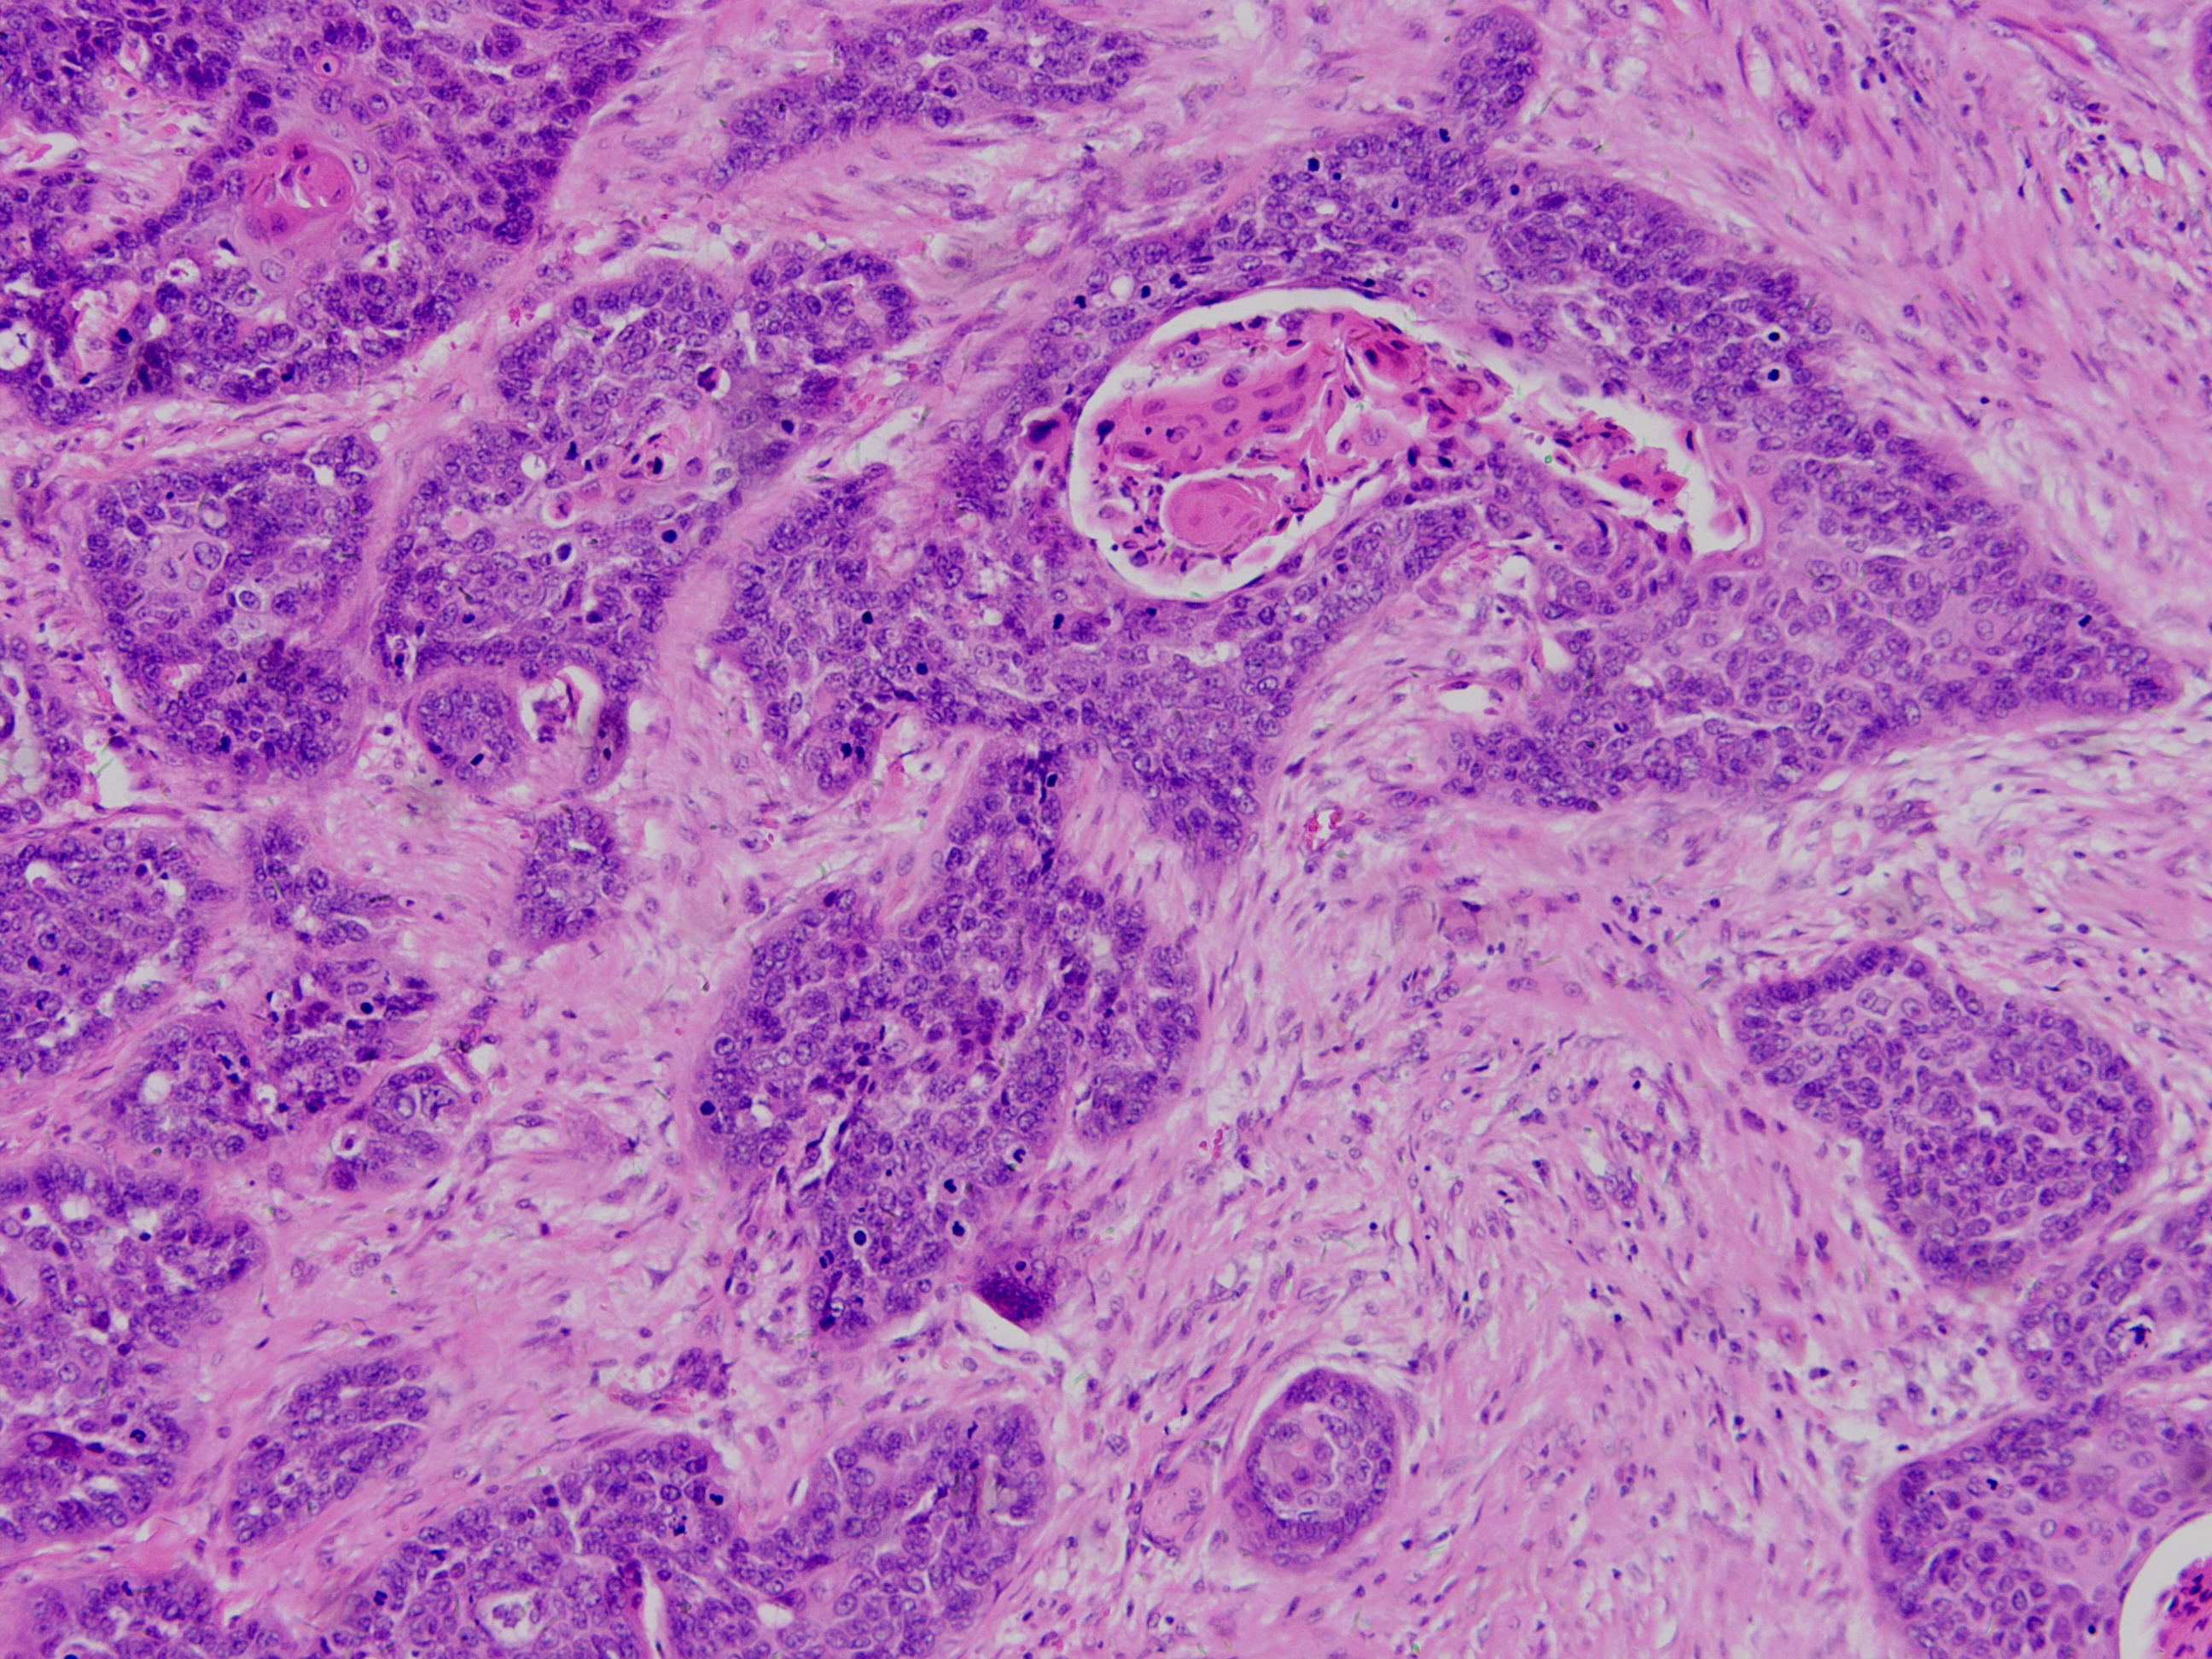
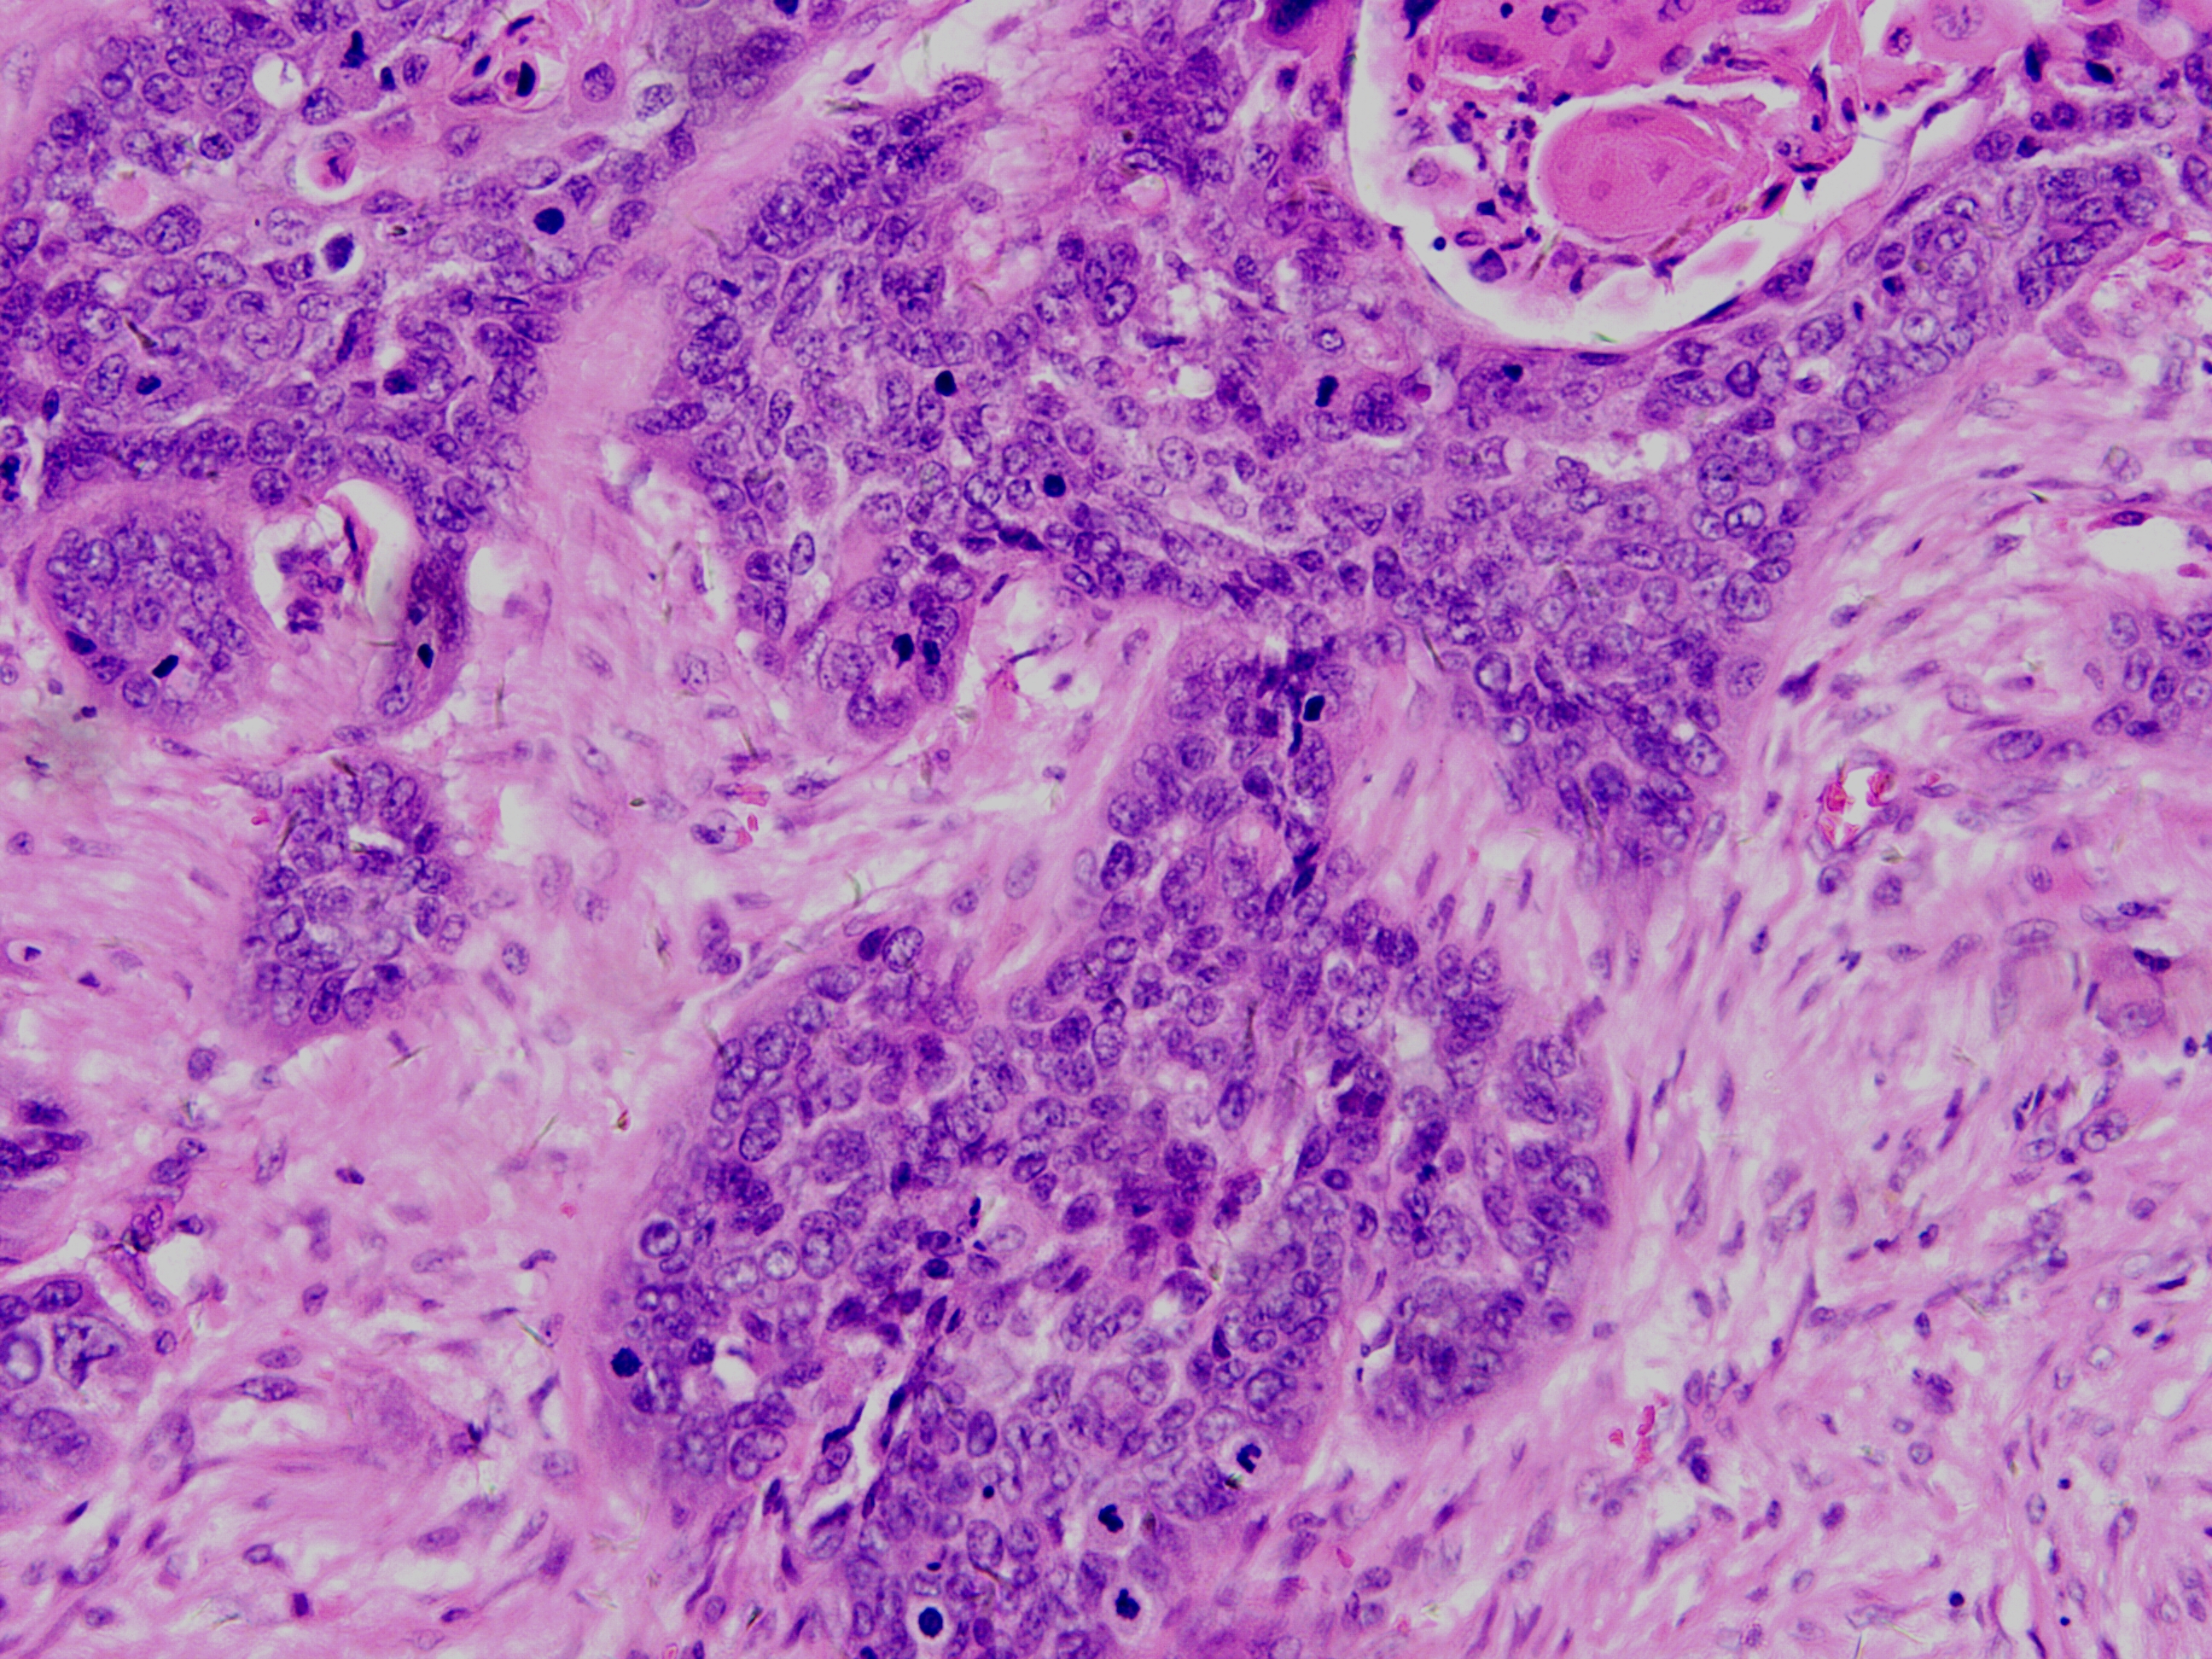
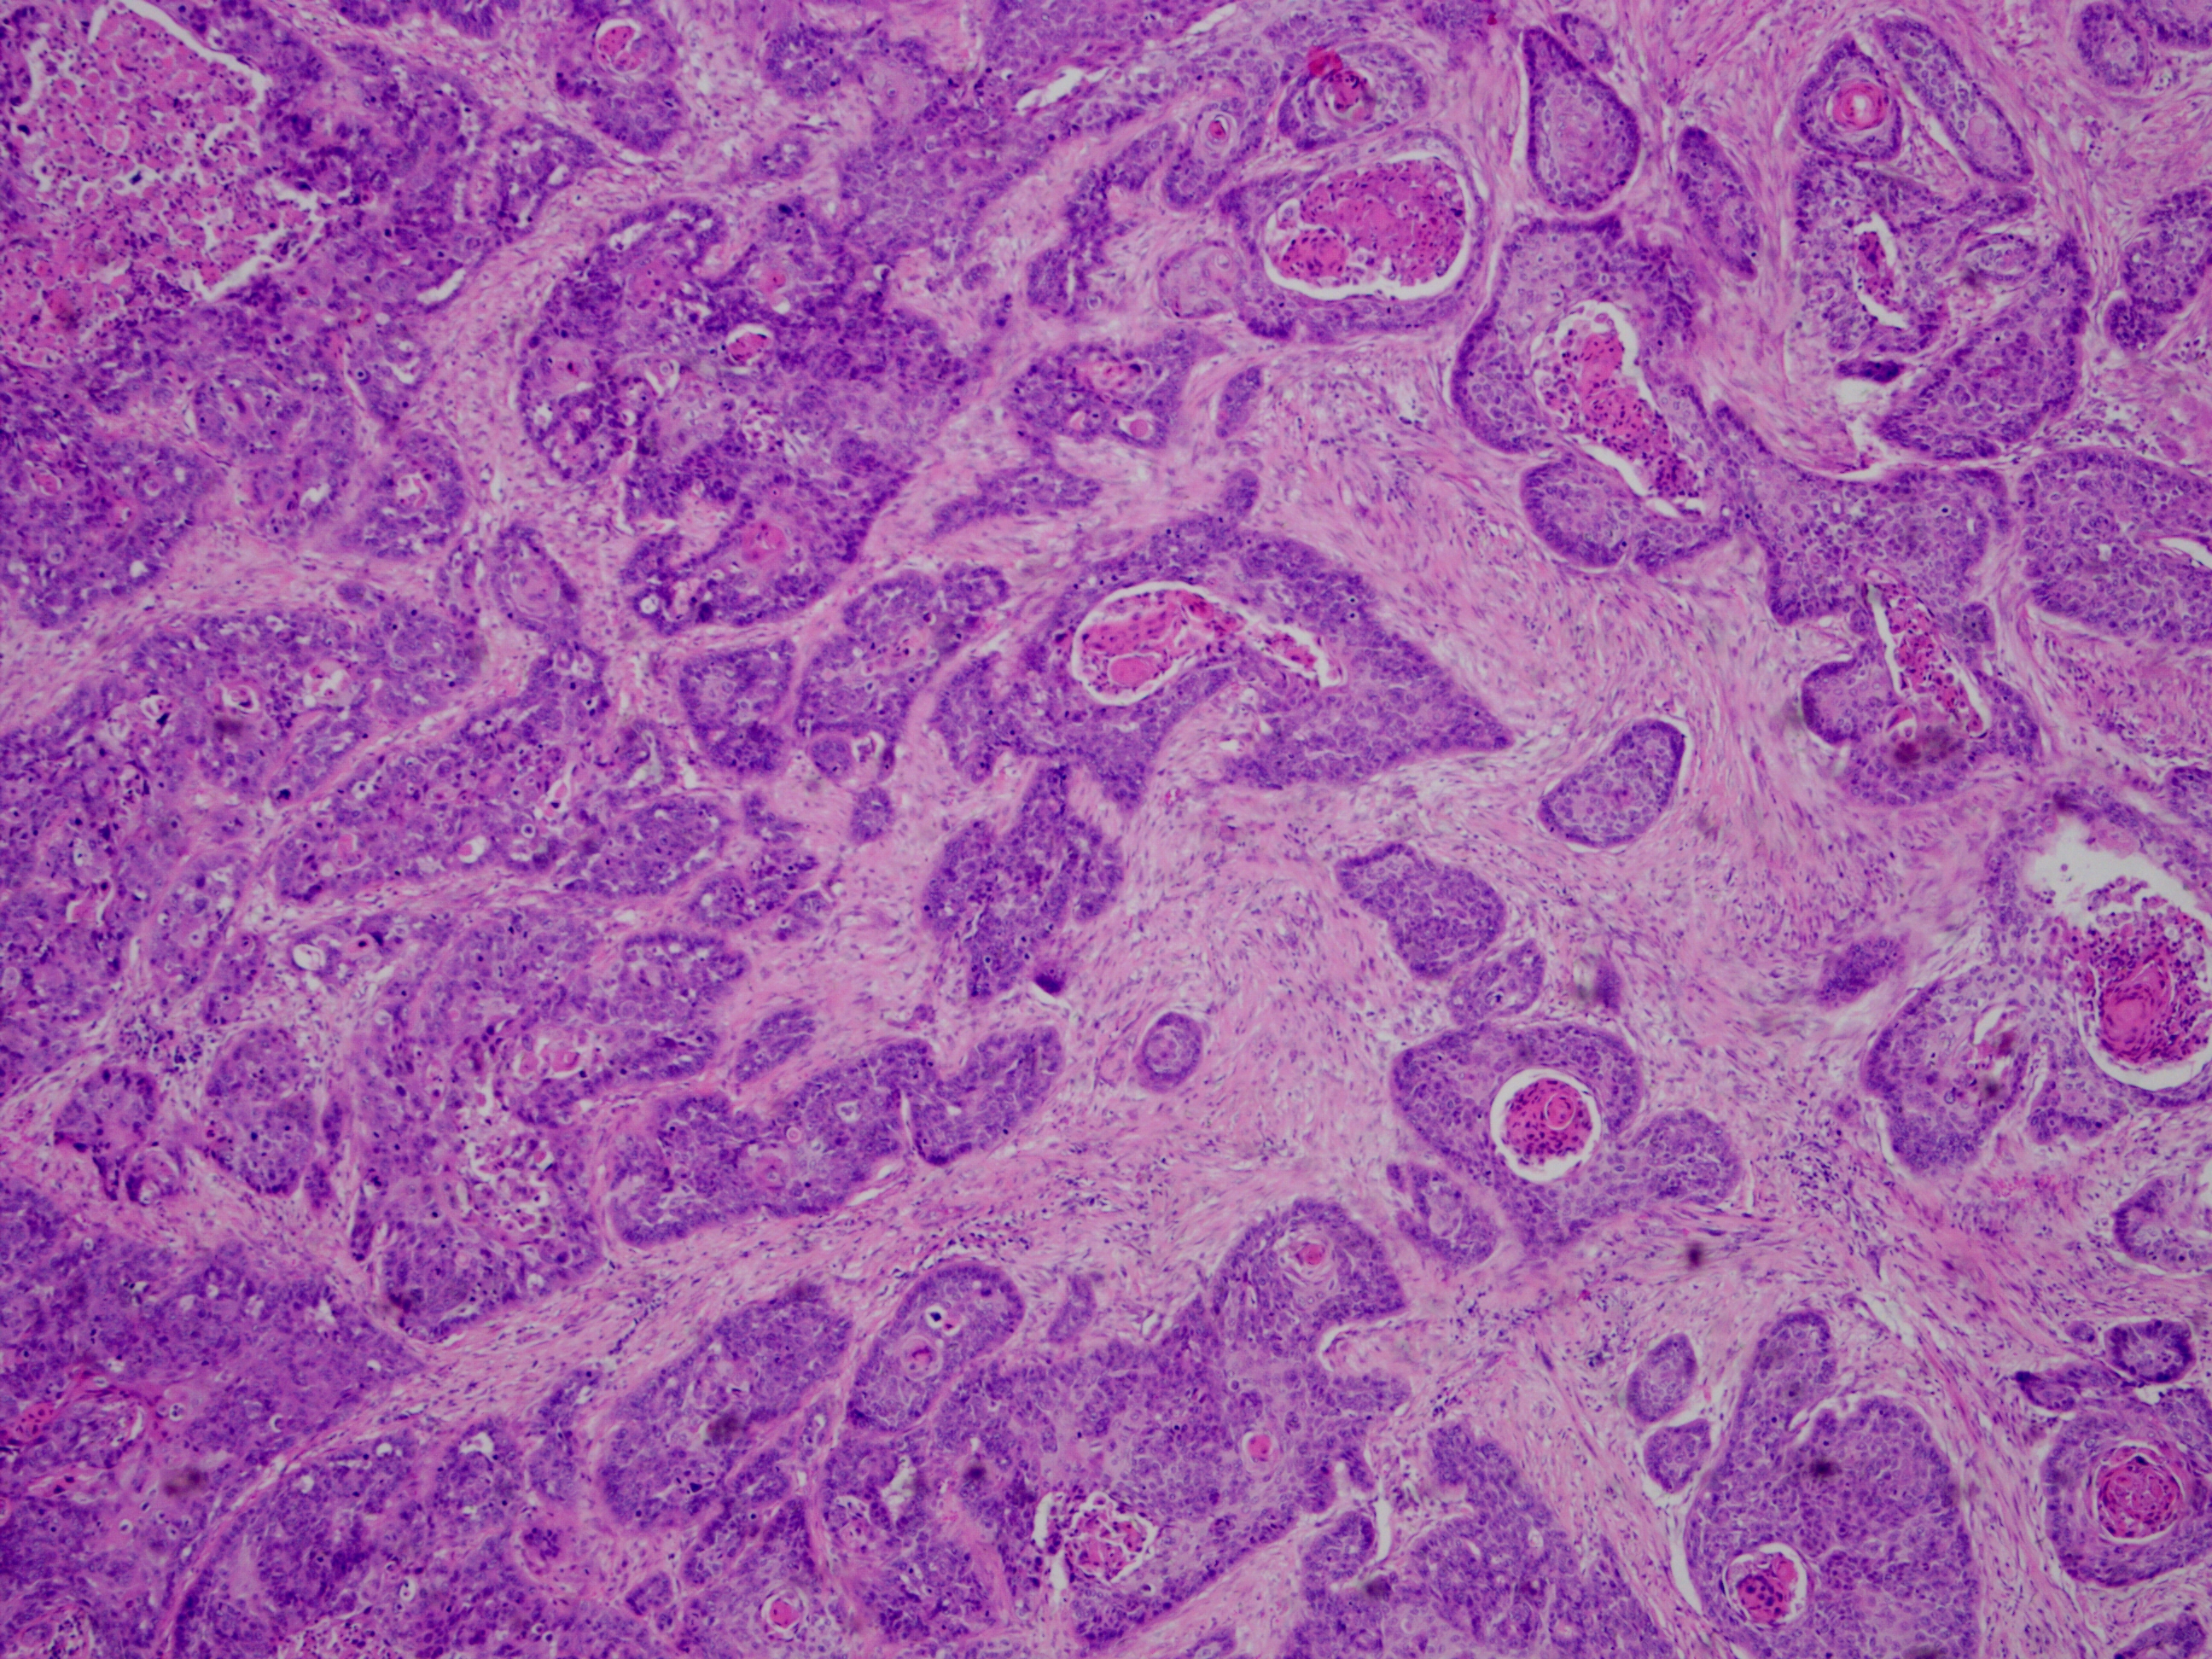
Hematoxylin and eosin section from the mouth or throat, with the tumor core photographed through the microscope at original magnifications of x100, x200 and x40, in that order.
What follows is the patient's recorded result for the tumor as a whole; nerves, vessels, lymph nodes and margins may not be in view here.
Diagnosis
Squamous cell carcinoma (SCC), moderately differentiated.
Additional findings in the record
No evidence of vascular invasion or perineural invasion (PNI) is recorded. The resection margin was recorded as negative.